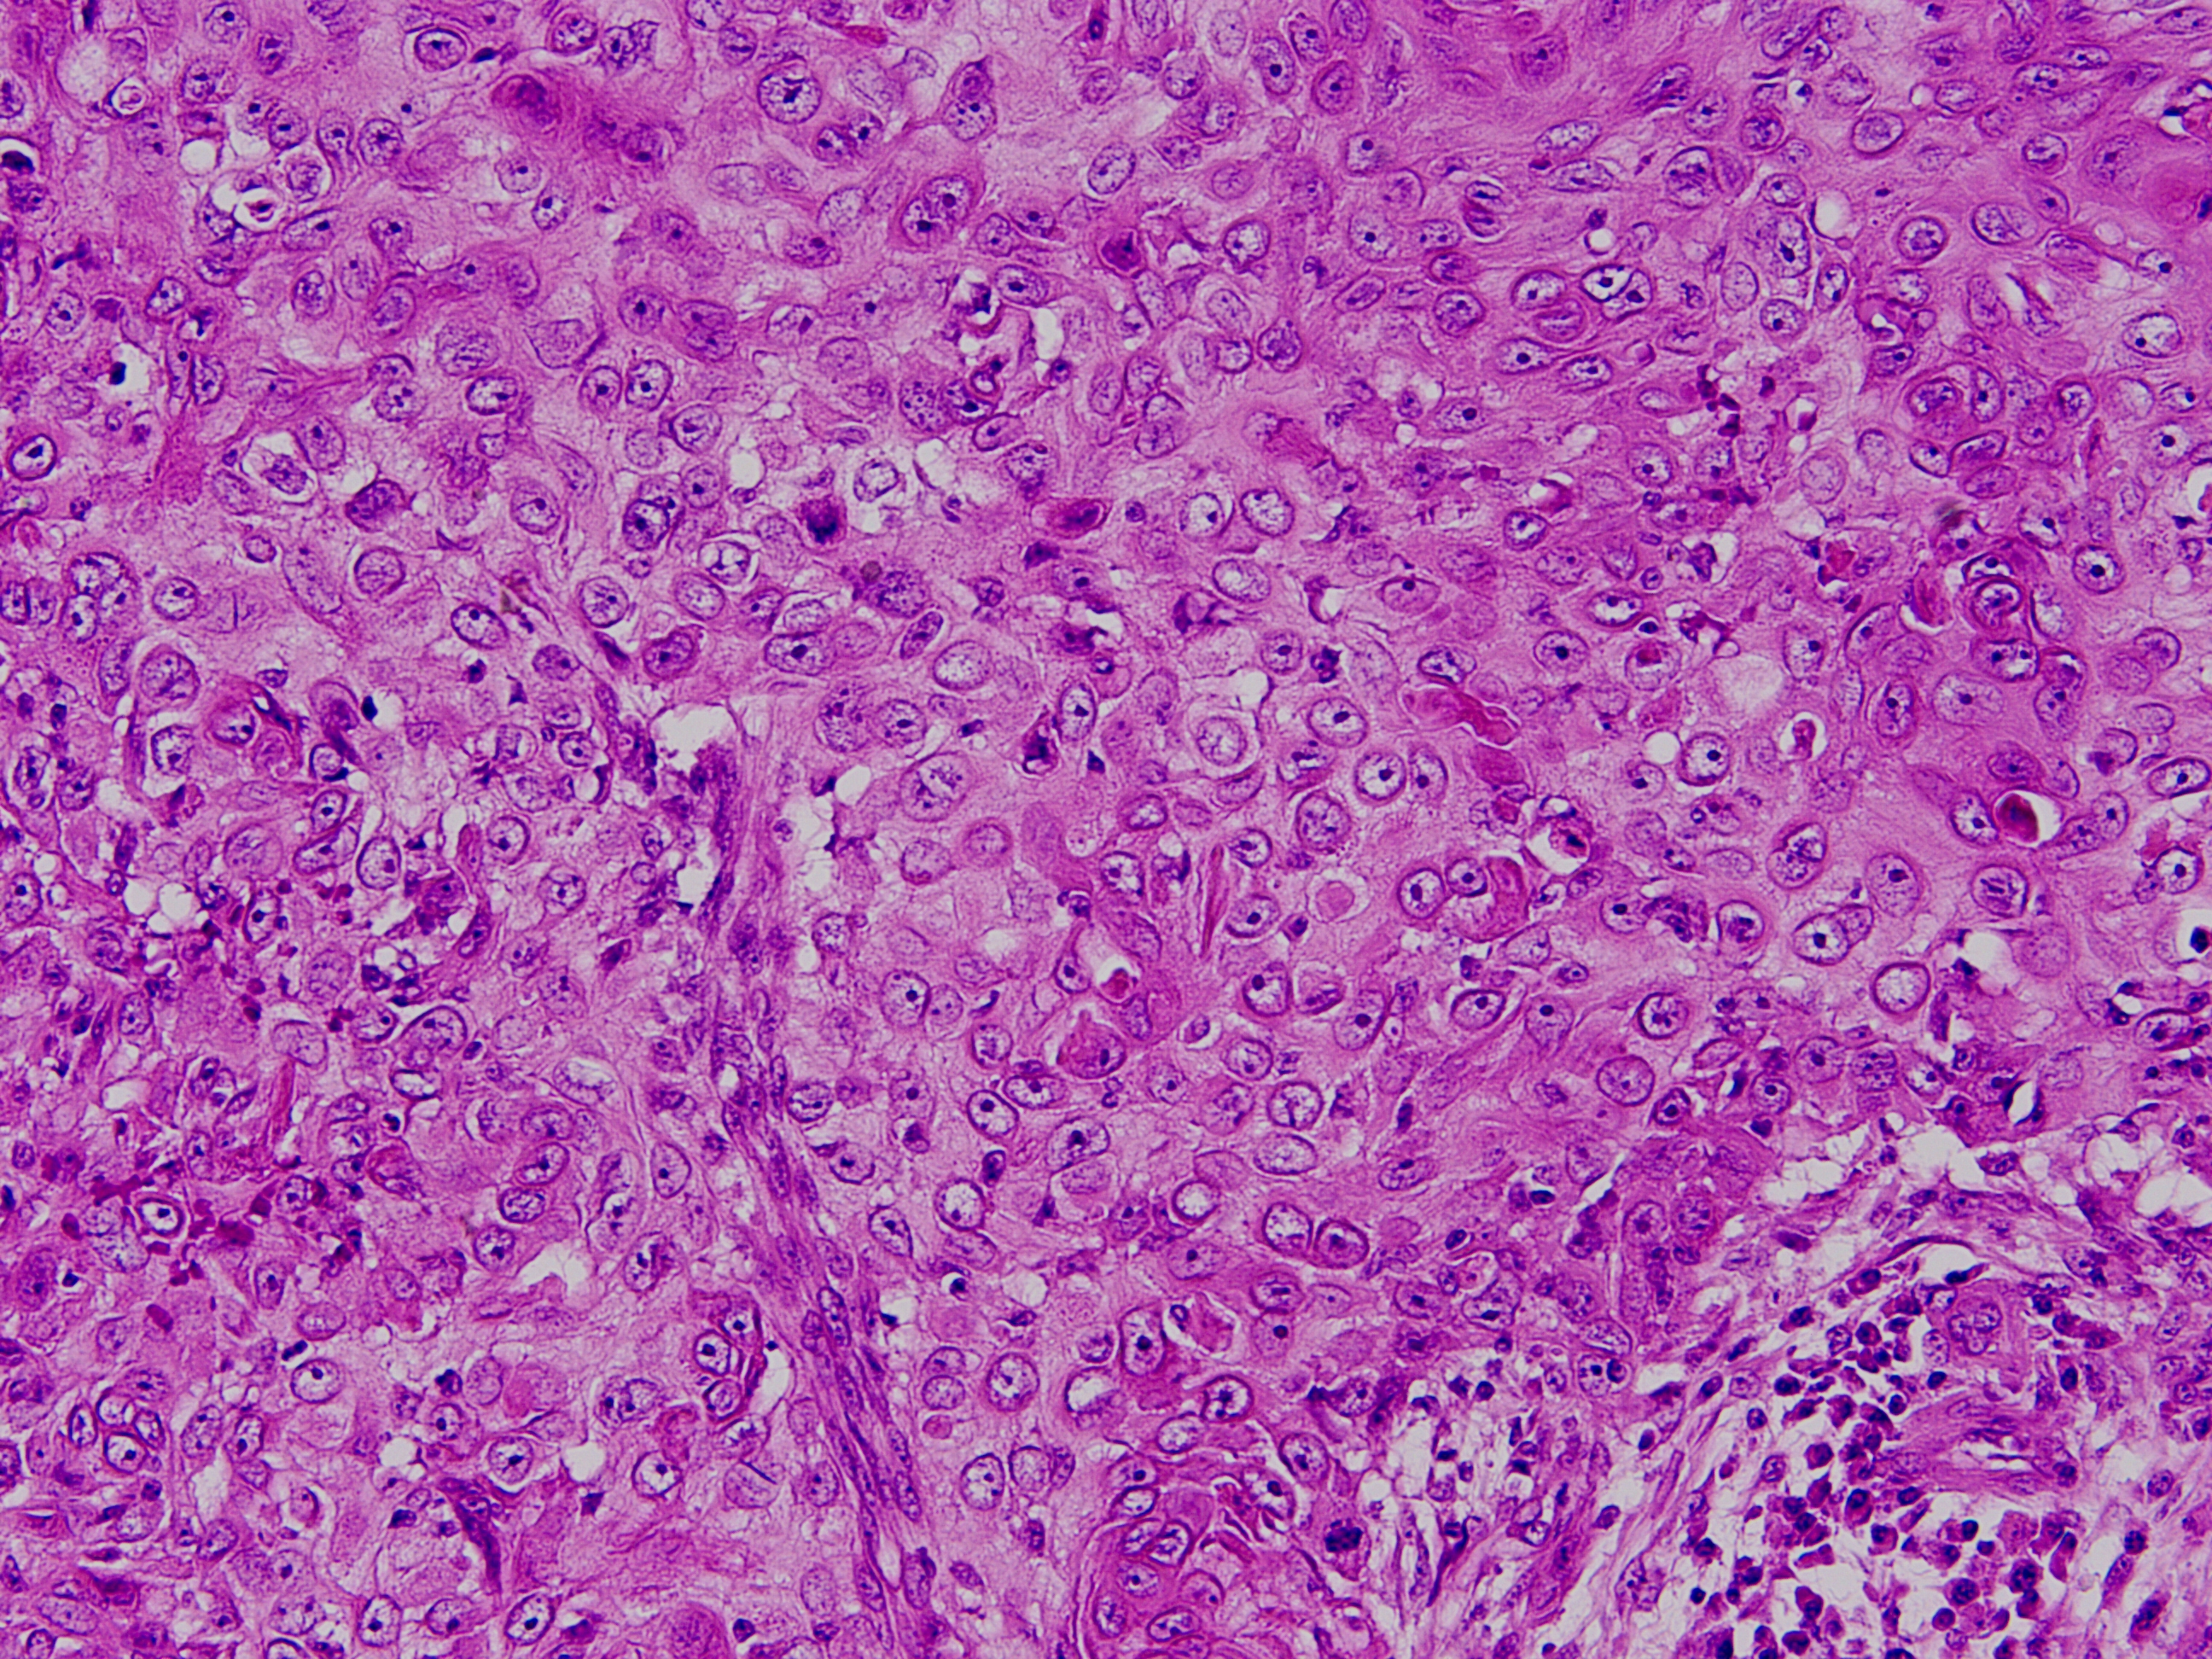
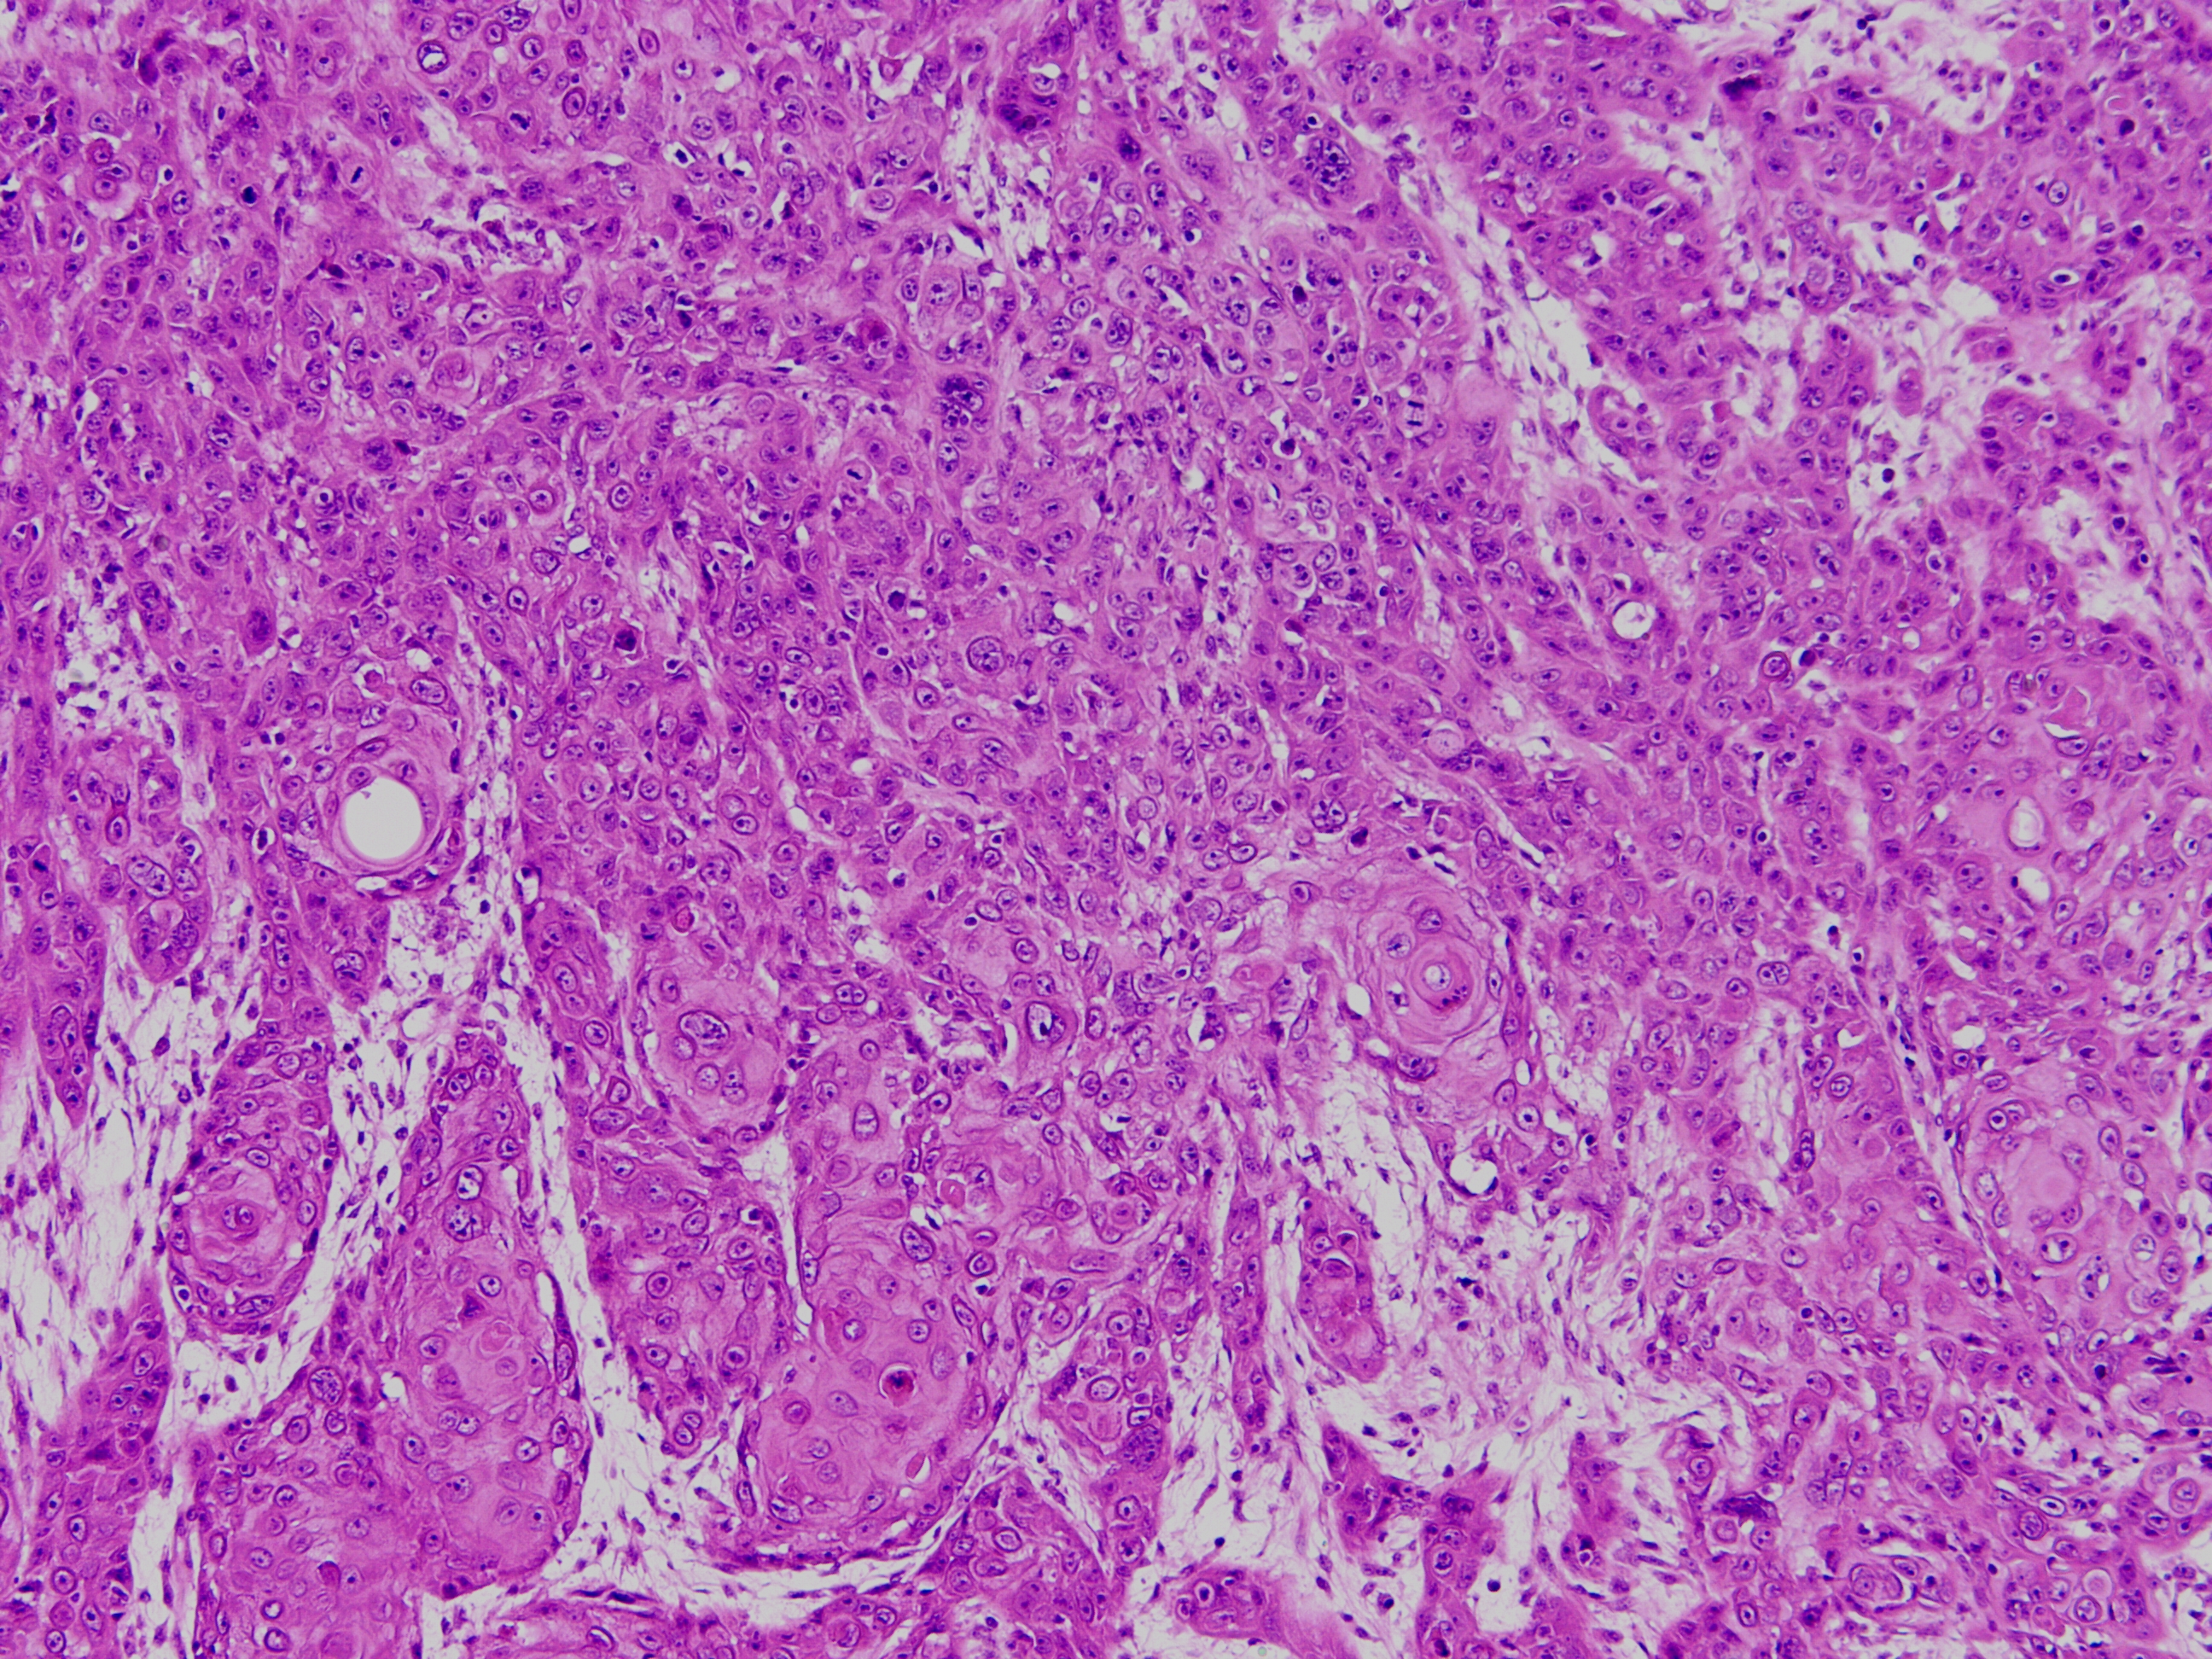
(H&E, total magnification 100×)
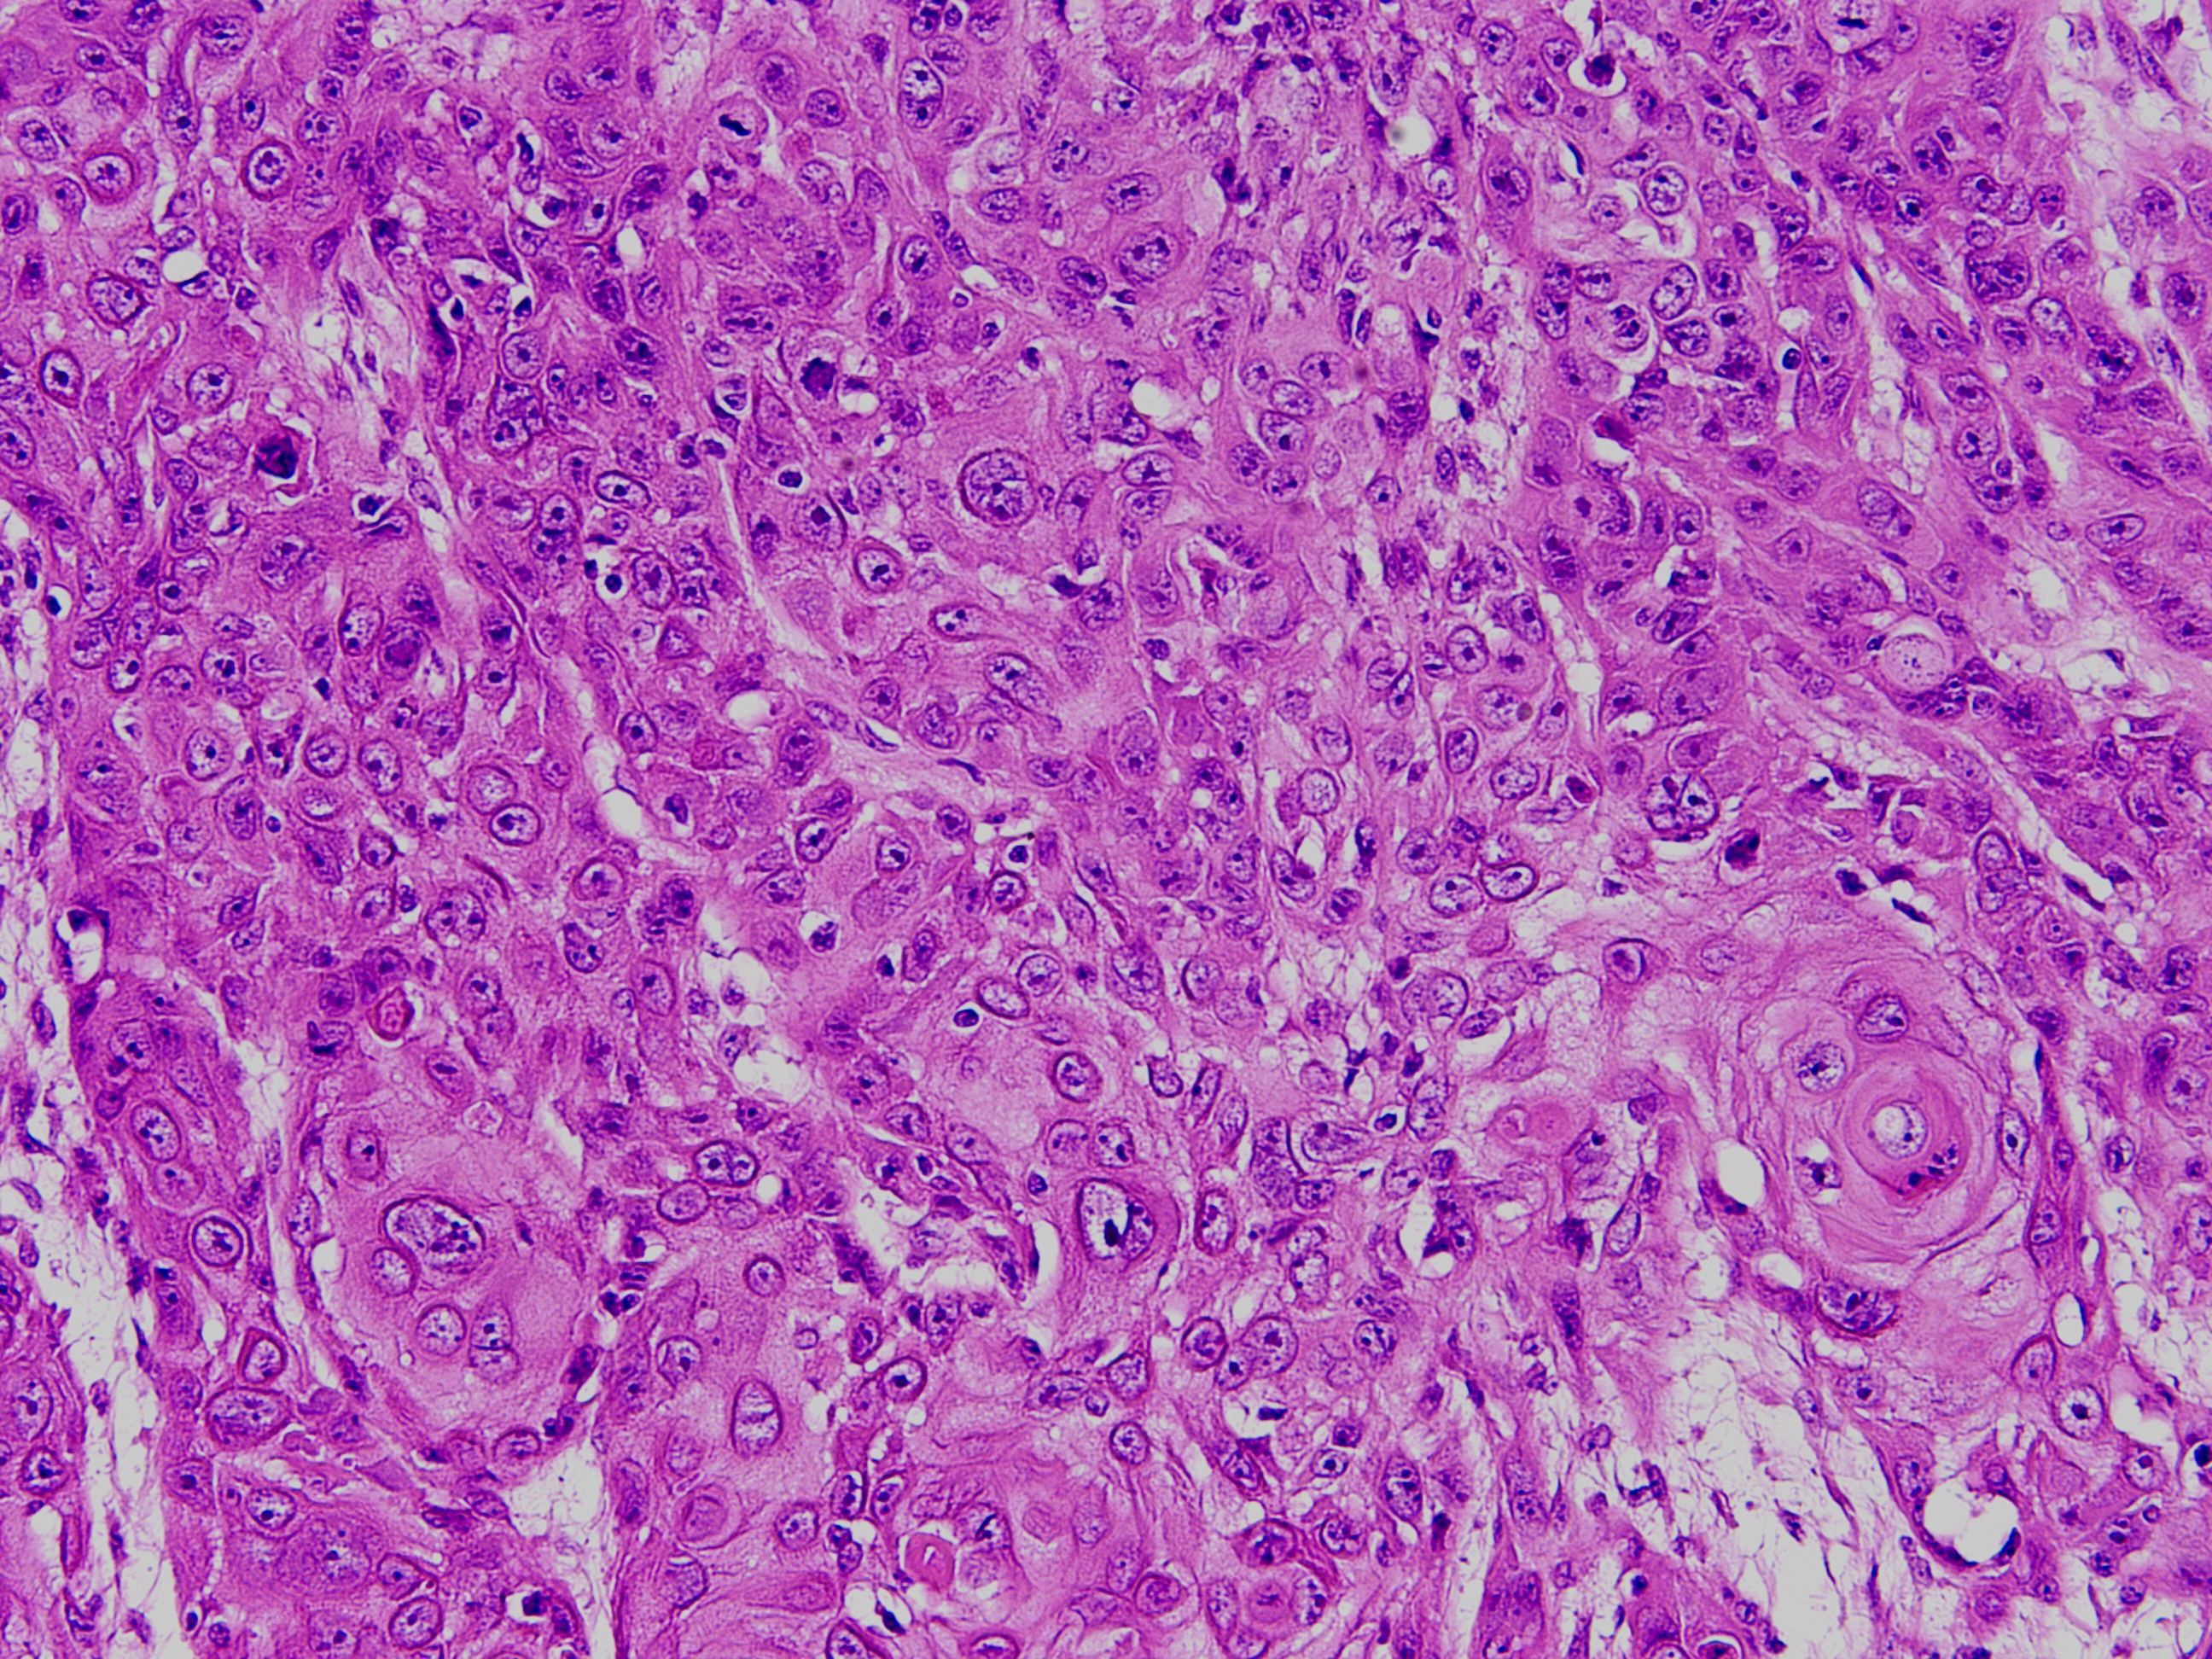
(H&E, total magnification 200×)
Formalin-fixed, paraffin-embedded tissue from the gingiva or jaw, stained with H&E; three microscope photos from the center of the lesion.
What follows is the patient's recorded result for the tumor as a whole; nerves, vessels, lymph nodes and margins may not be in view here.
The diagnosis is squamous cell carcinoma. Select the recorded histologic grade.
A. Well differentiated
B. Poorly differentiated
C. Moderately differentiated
Moderately differentiated (option C).
The record notes lymph node metastasis. The record shows no perineural invasion or intravascular tumor emboli. The record gives the resection margin as clear of tumor.